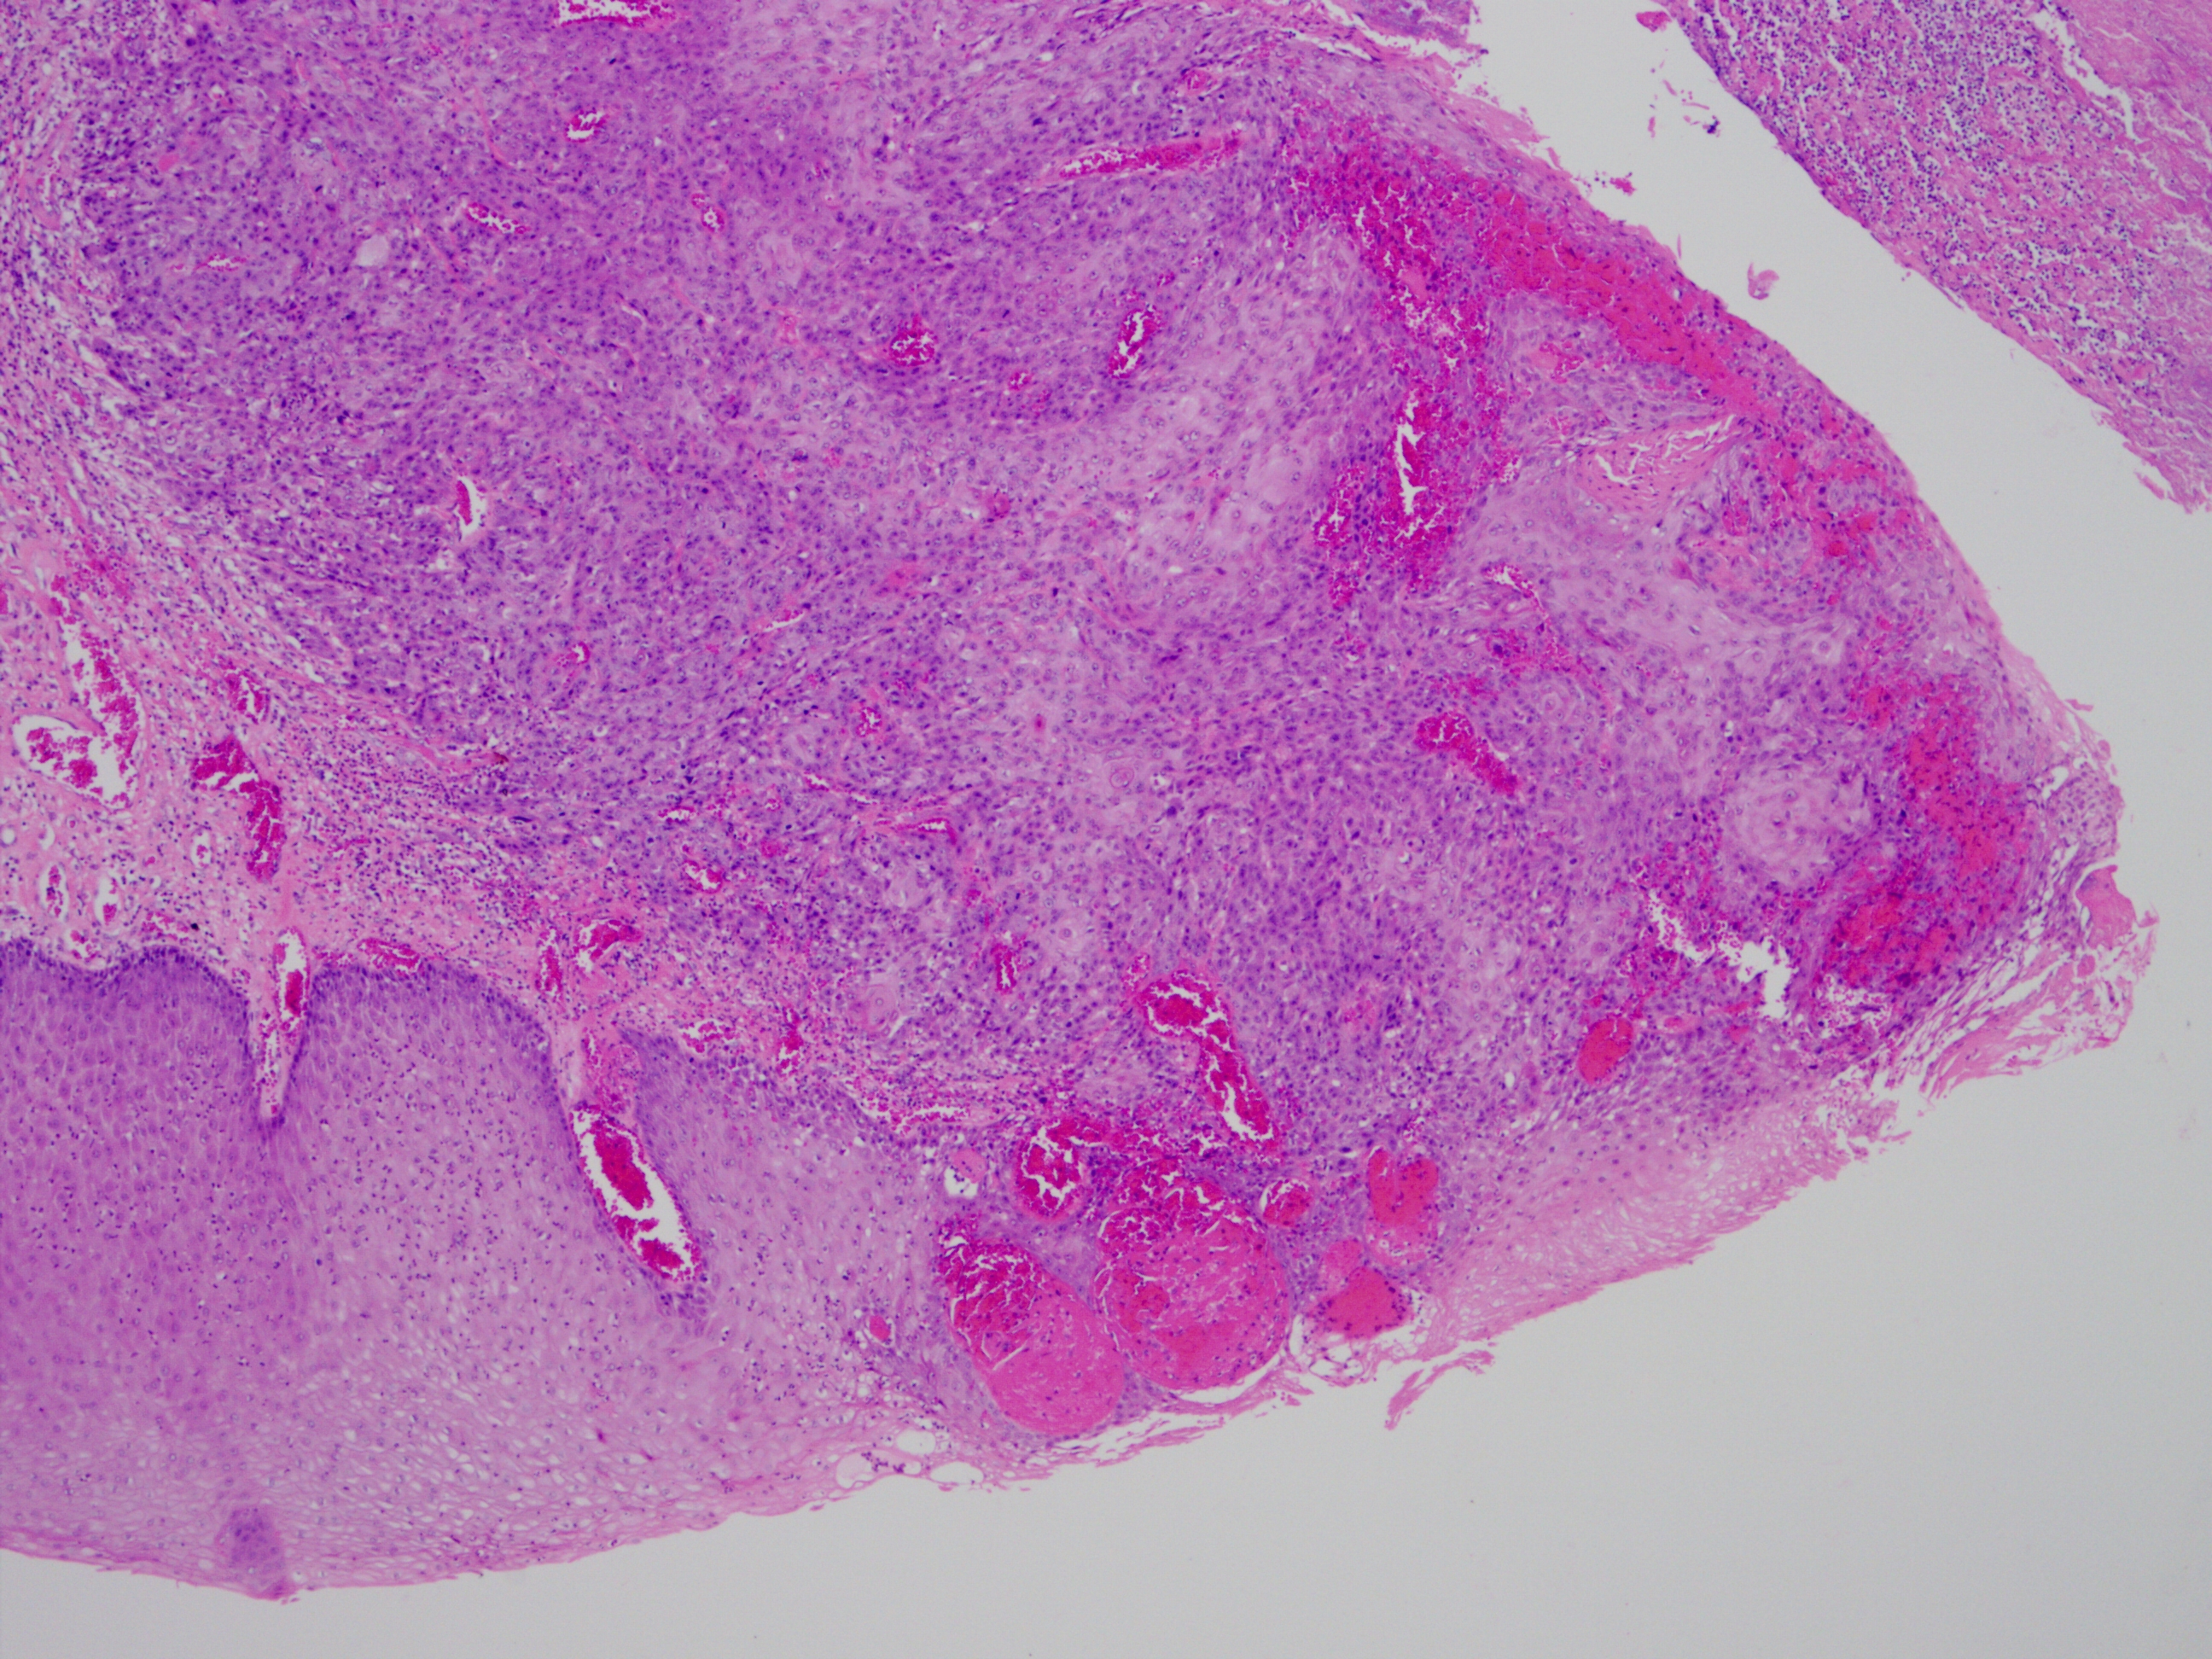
(H&E, ×40)
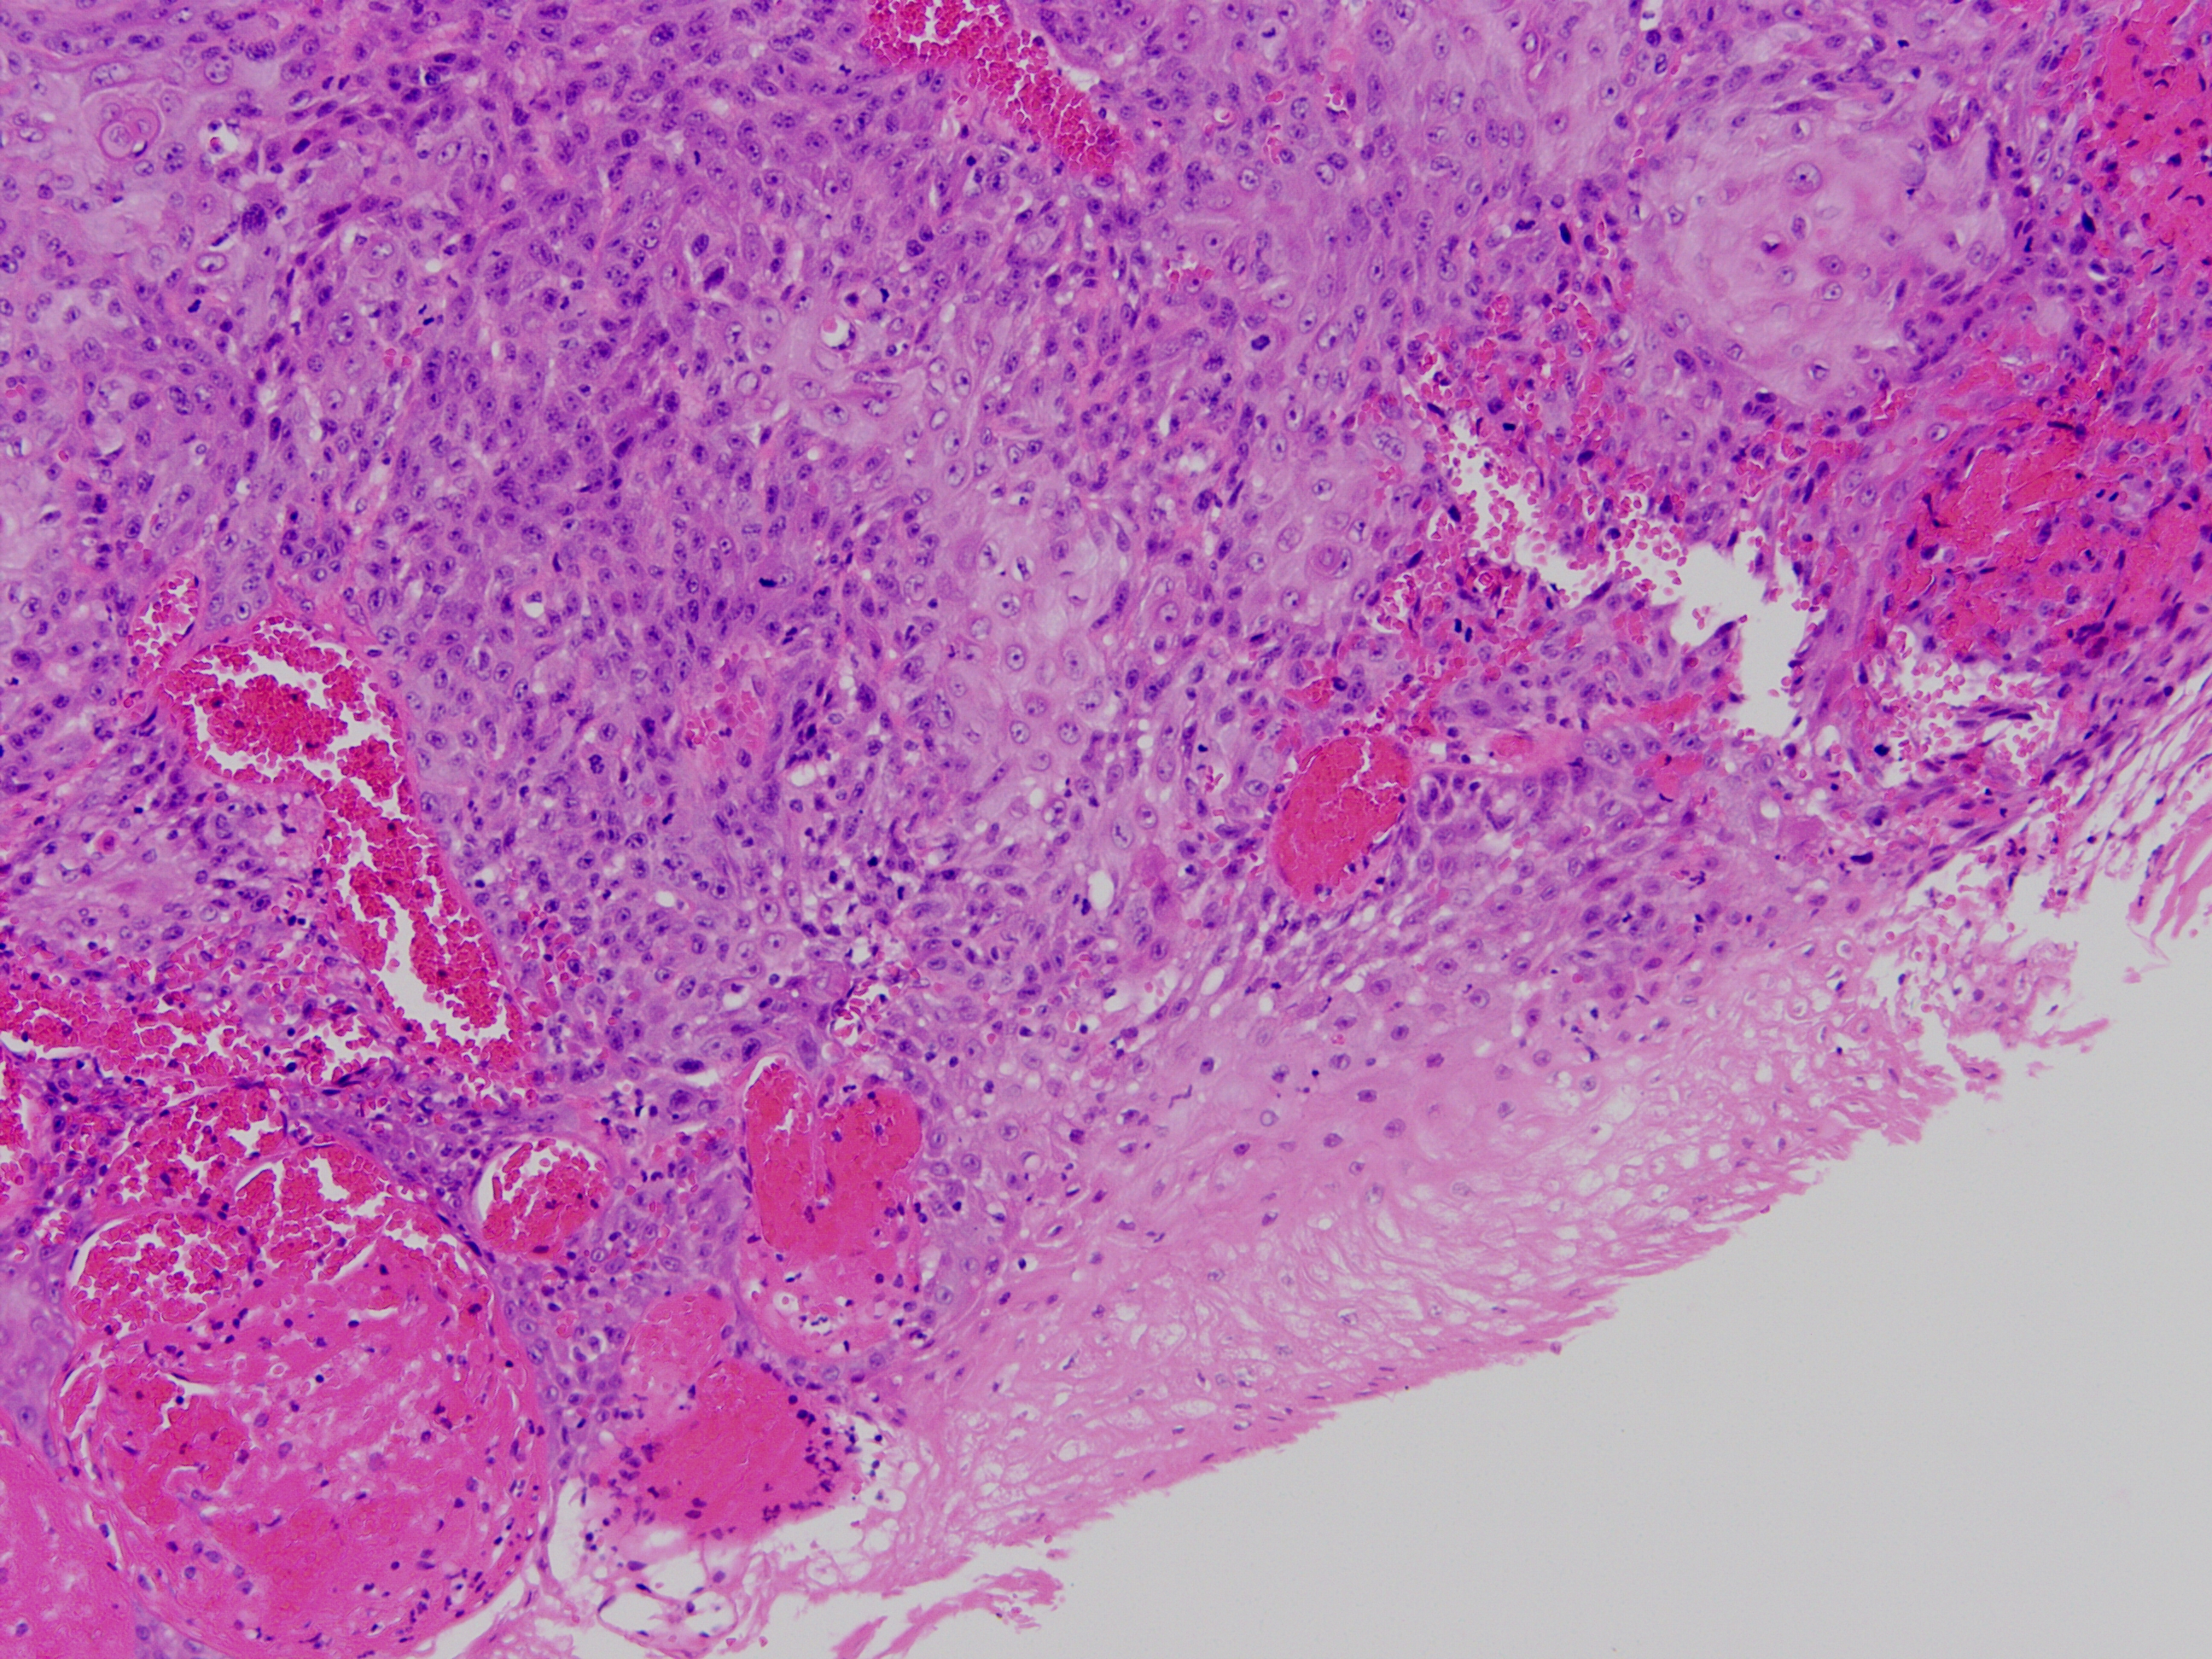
(H&E, ×100)
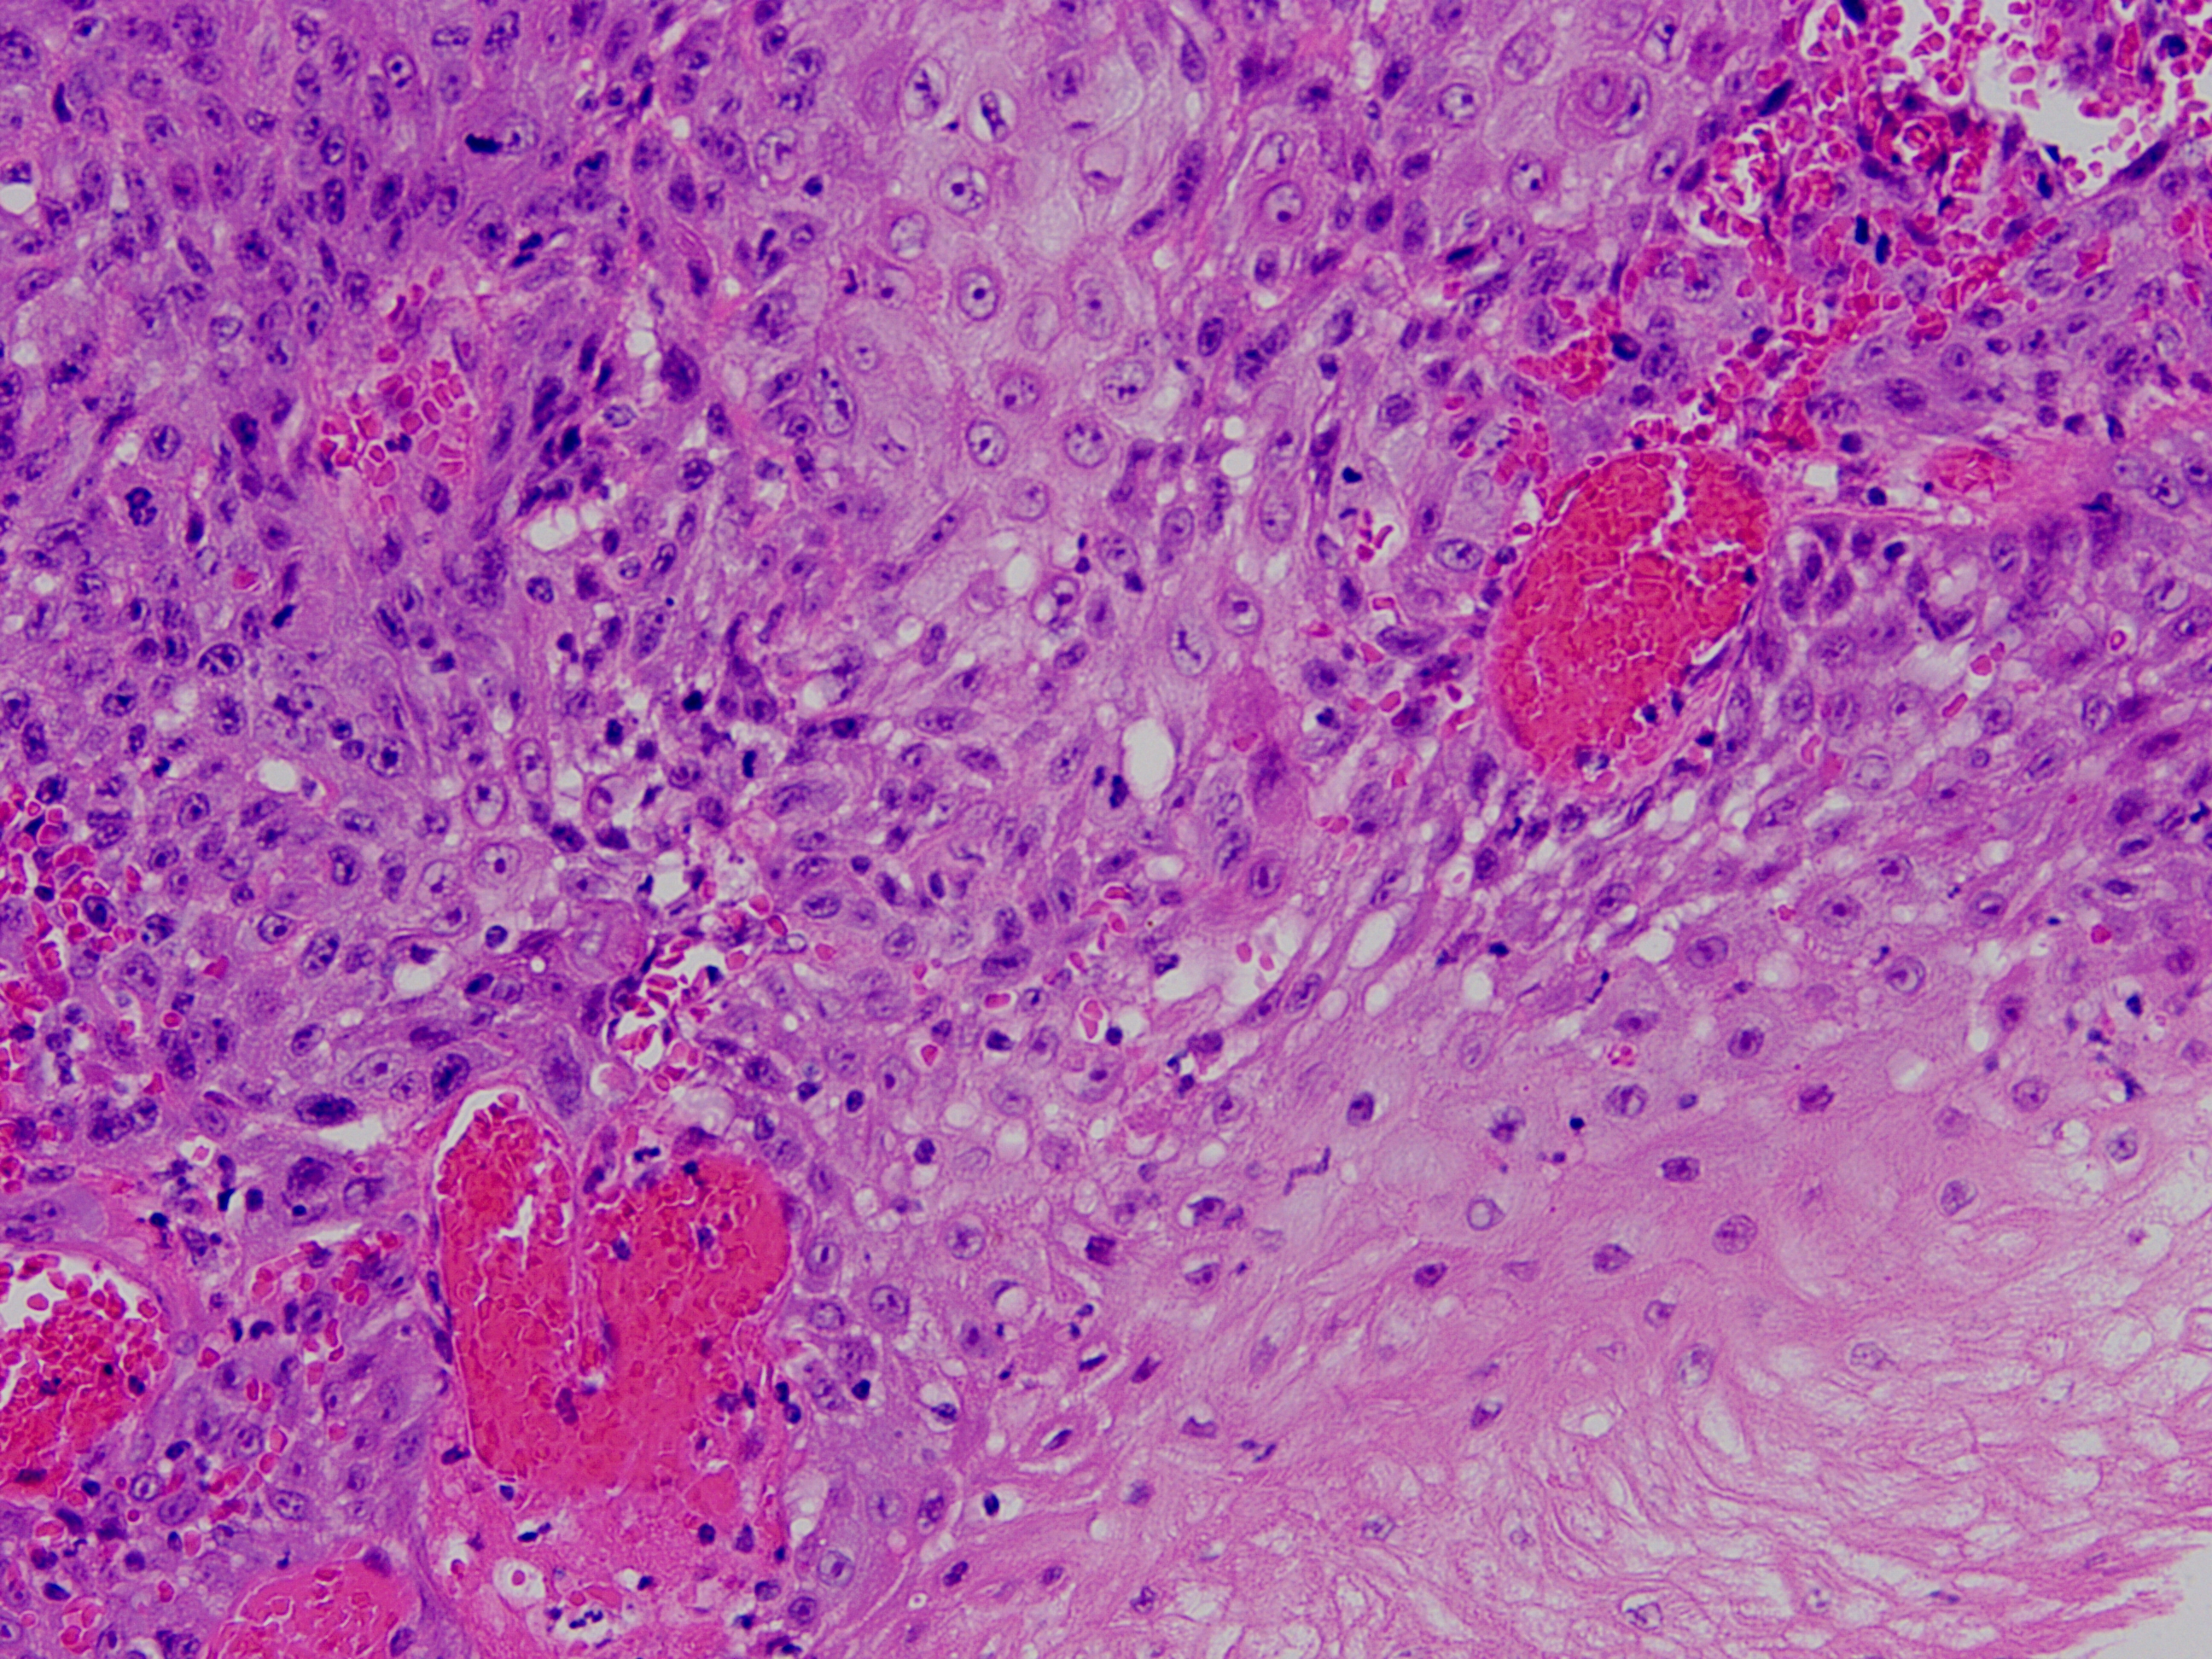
(H&E, ×200)
Histology of a lesion of the tongue (H&E). The pathologist photographed the lesion.
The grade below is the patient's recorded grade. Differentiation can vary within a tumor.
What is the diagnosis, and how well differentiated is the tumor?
Poorly differentiated squamous cell carcinoma of the tongue.